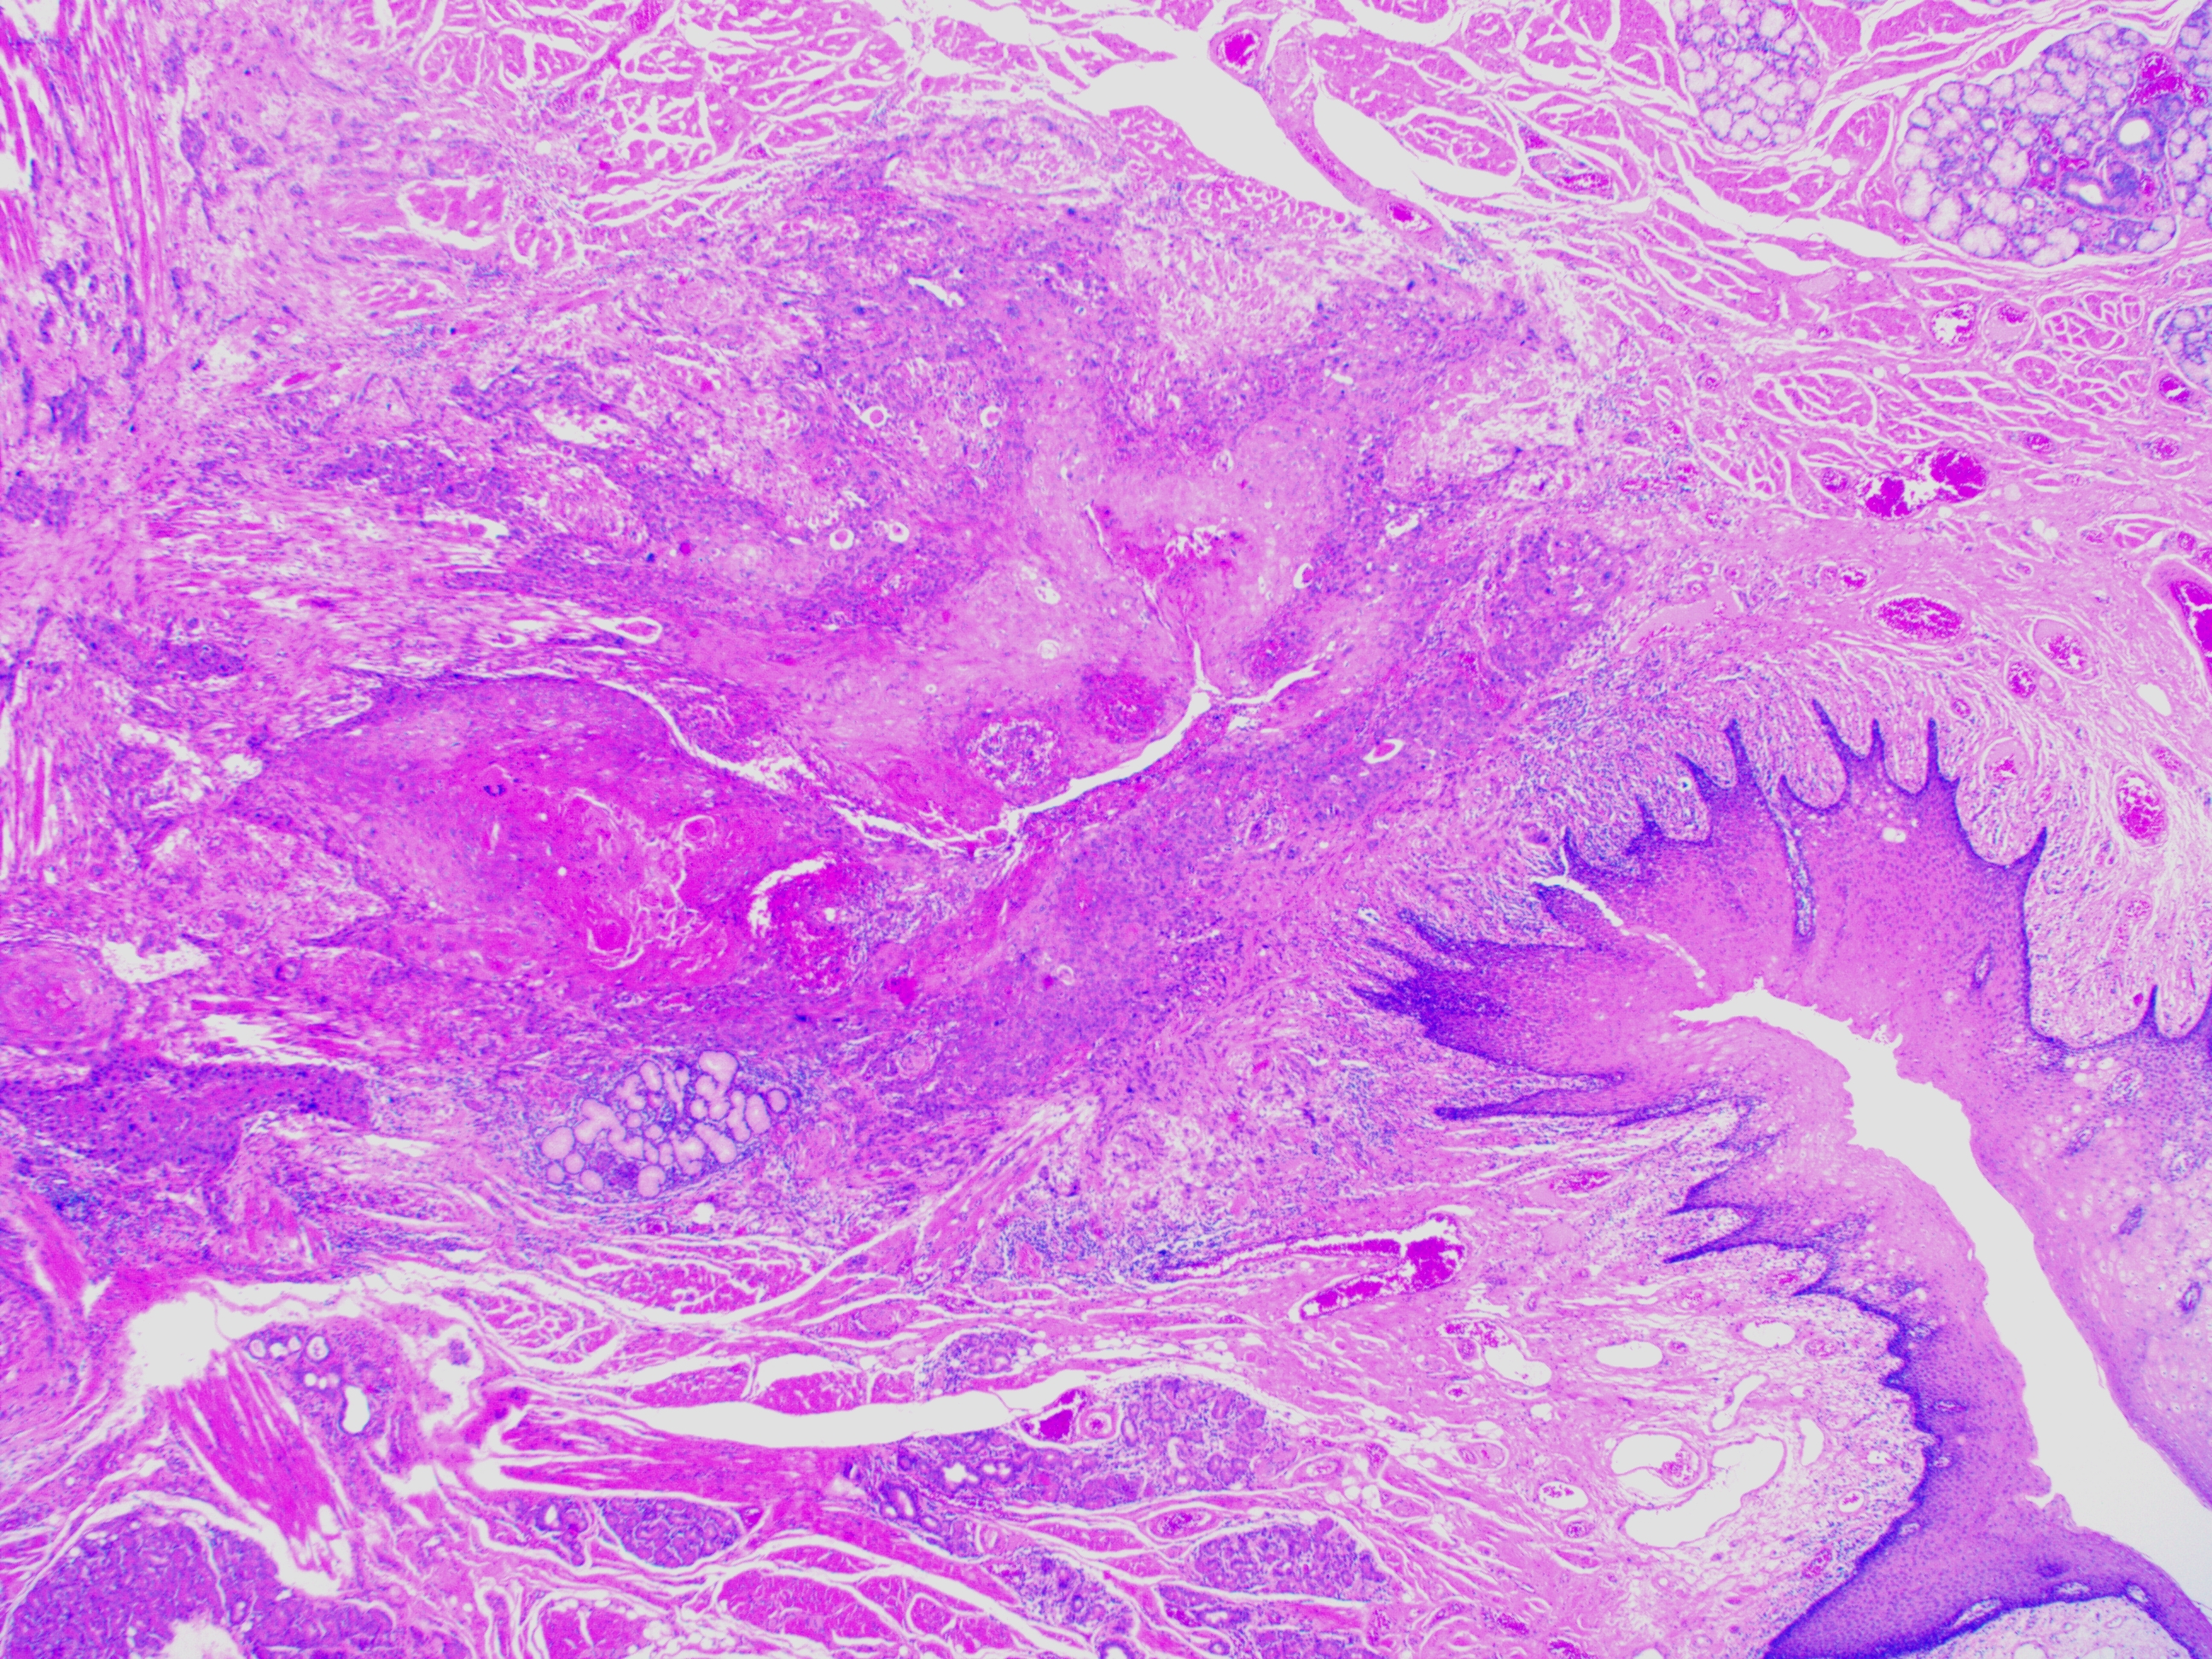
Image 1: H&E stain, 2× objective.
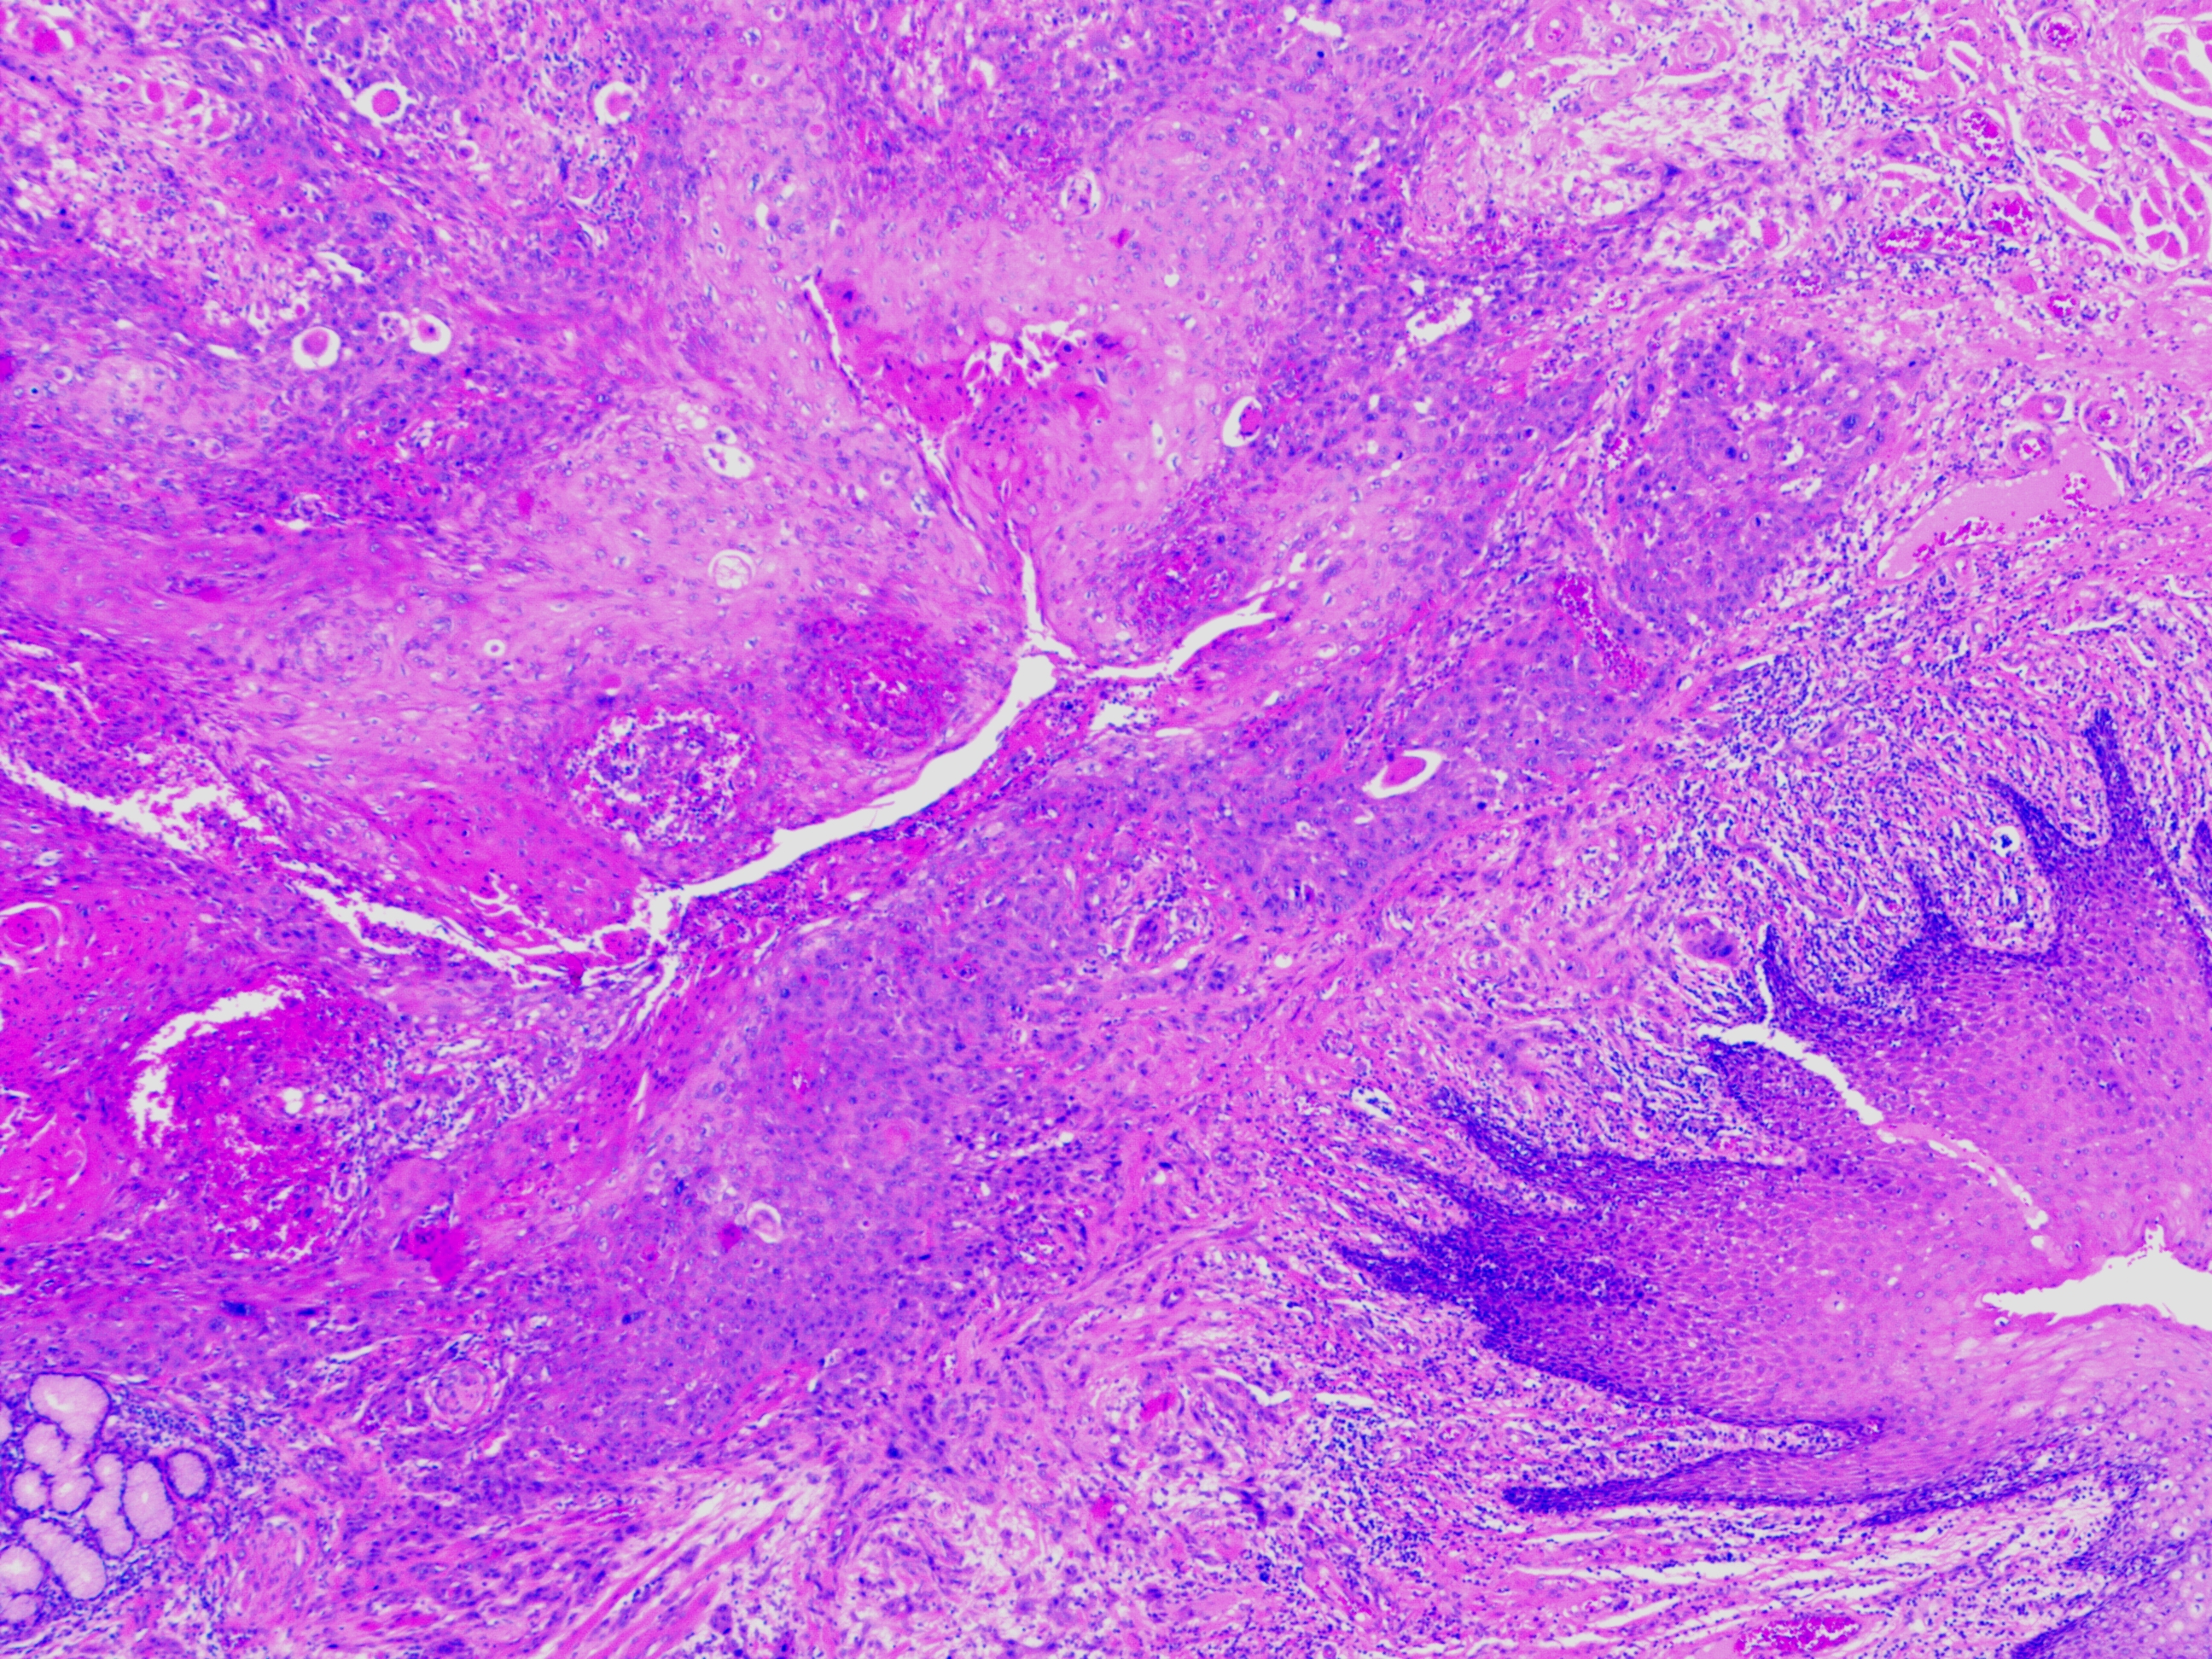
Image 2: H&E stain, 4× objective.
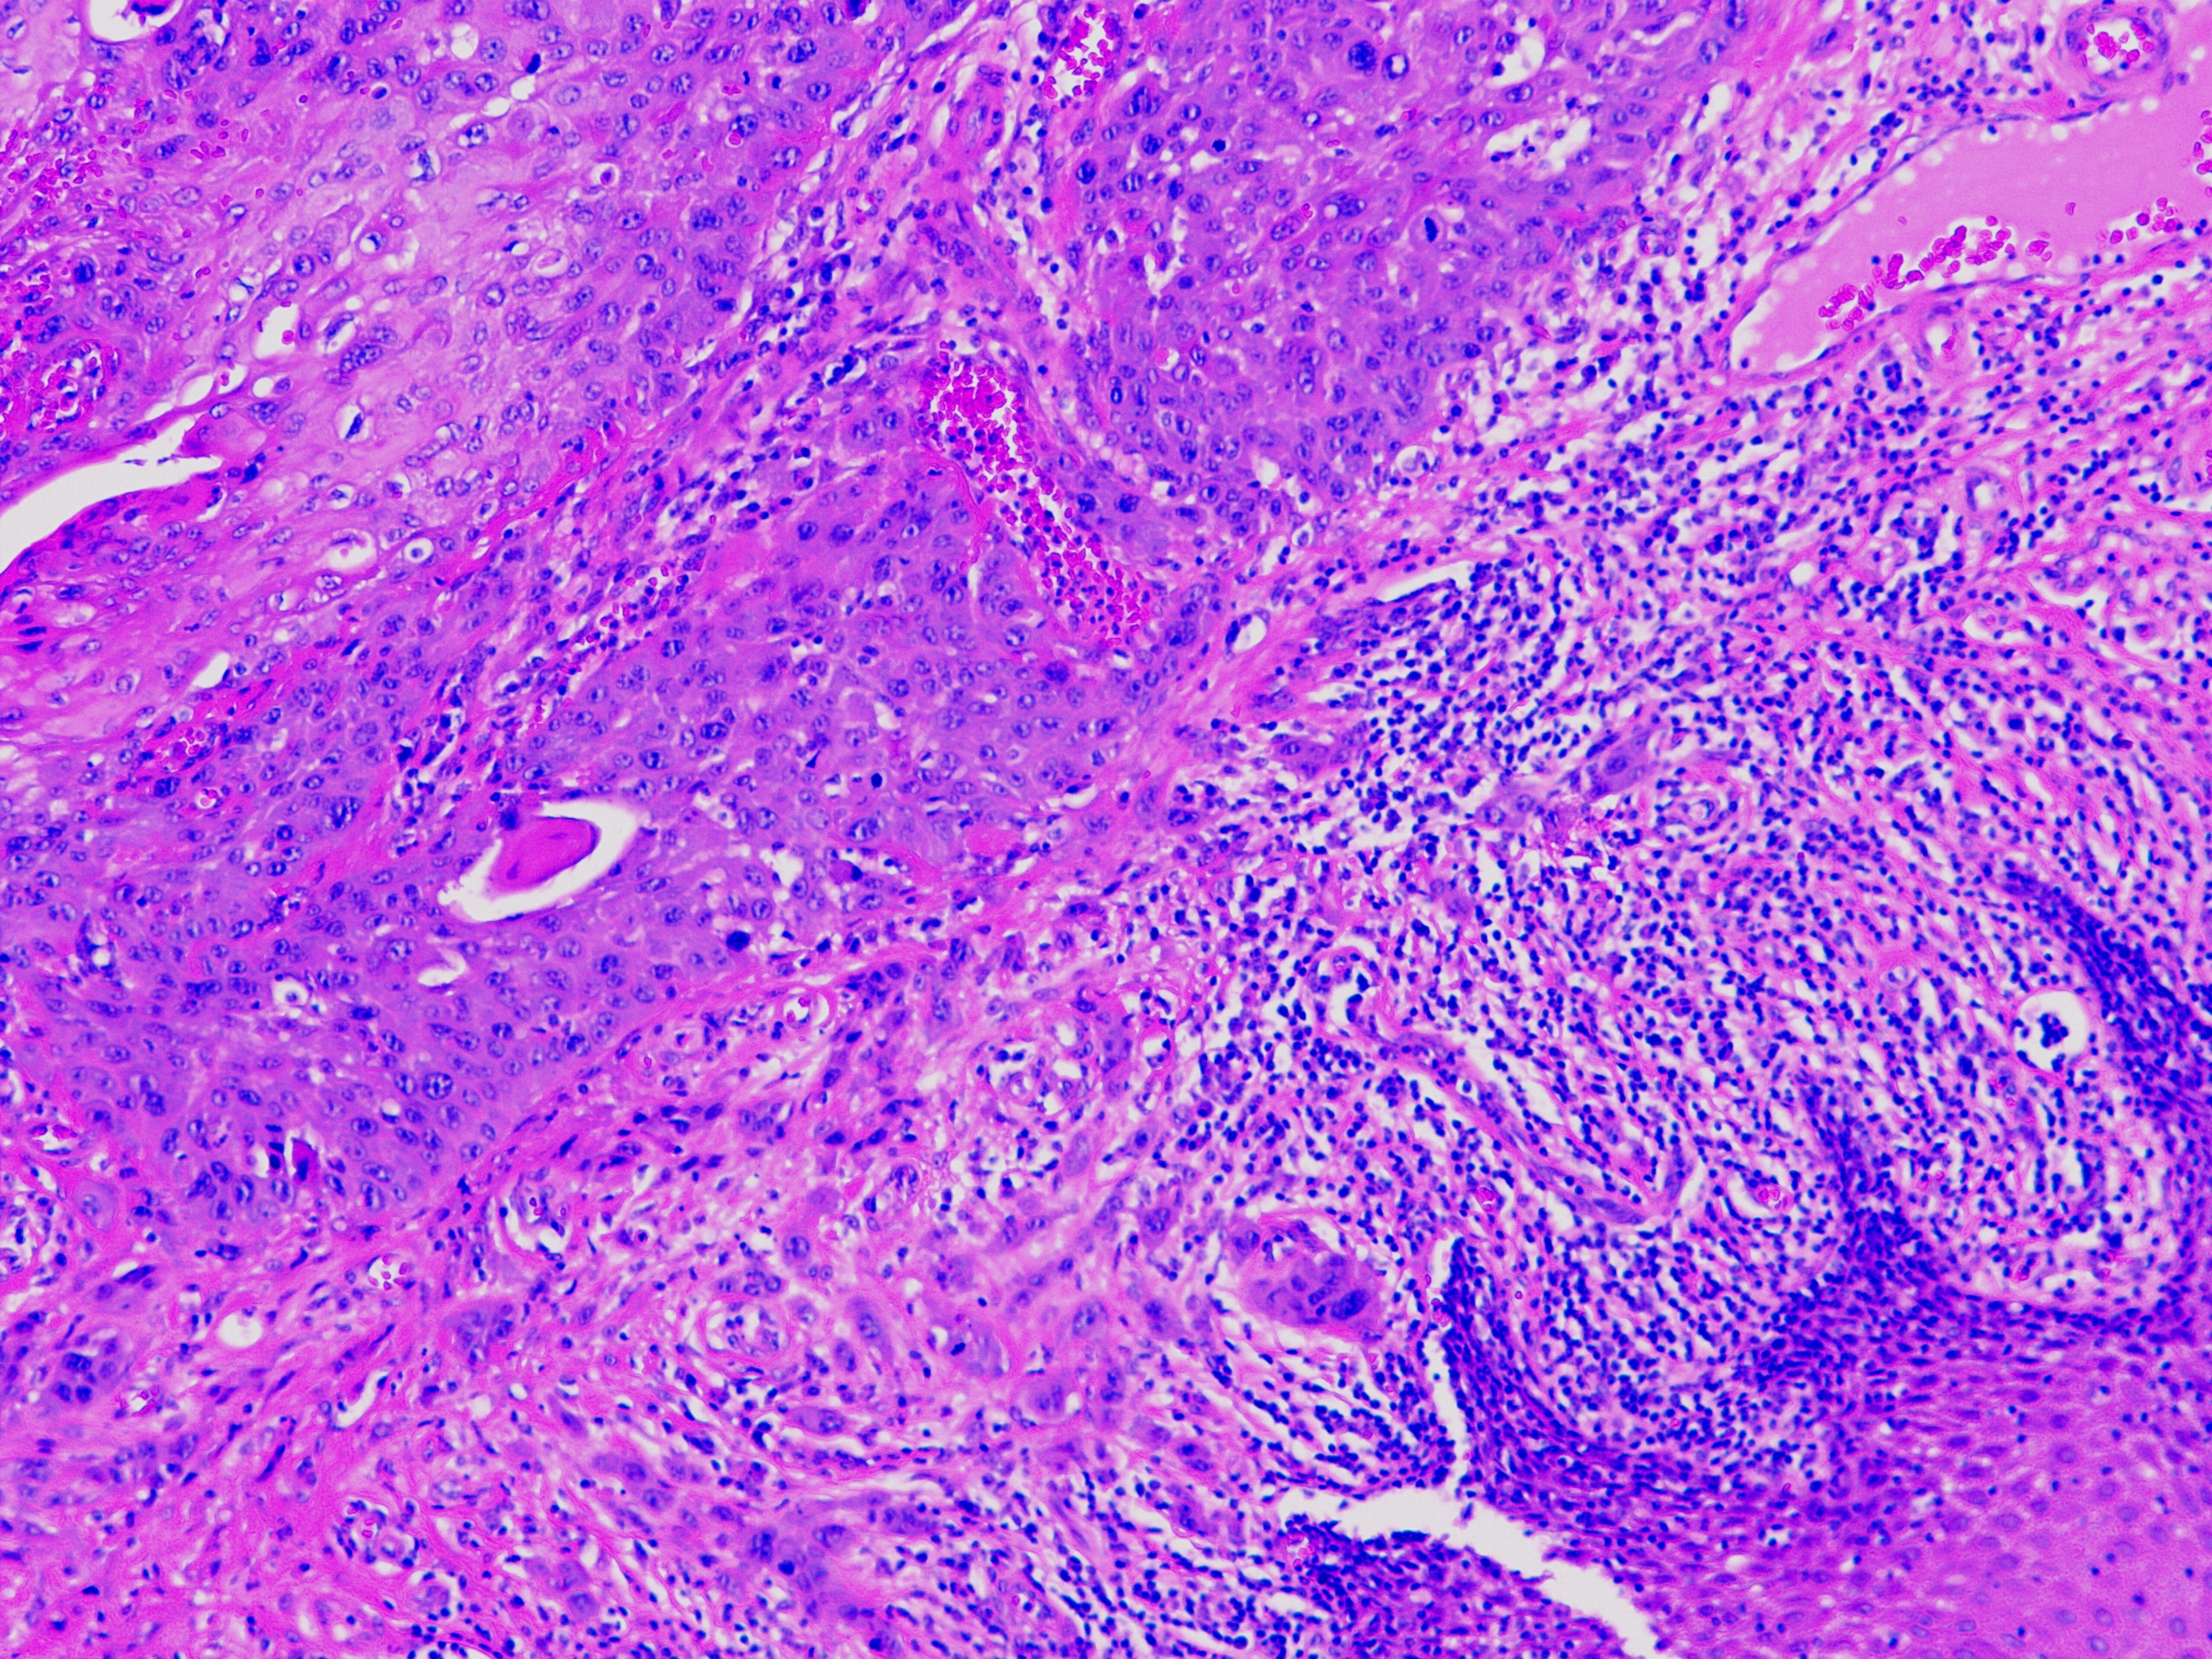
Image 3: H&E stain, 10× objective.
Three views of one area: a lesion removed from the tongue, stained with H&E, showing the tumor.
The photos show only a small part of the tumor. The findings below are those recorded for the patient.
Diagnosis: oral squamous cell carcinoma
Histologic grade: moderately differentiated
Intravascular tumor emboli: none recorded
Perineural invasion: none recorded
Surgical margin: clear of tumor